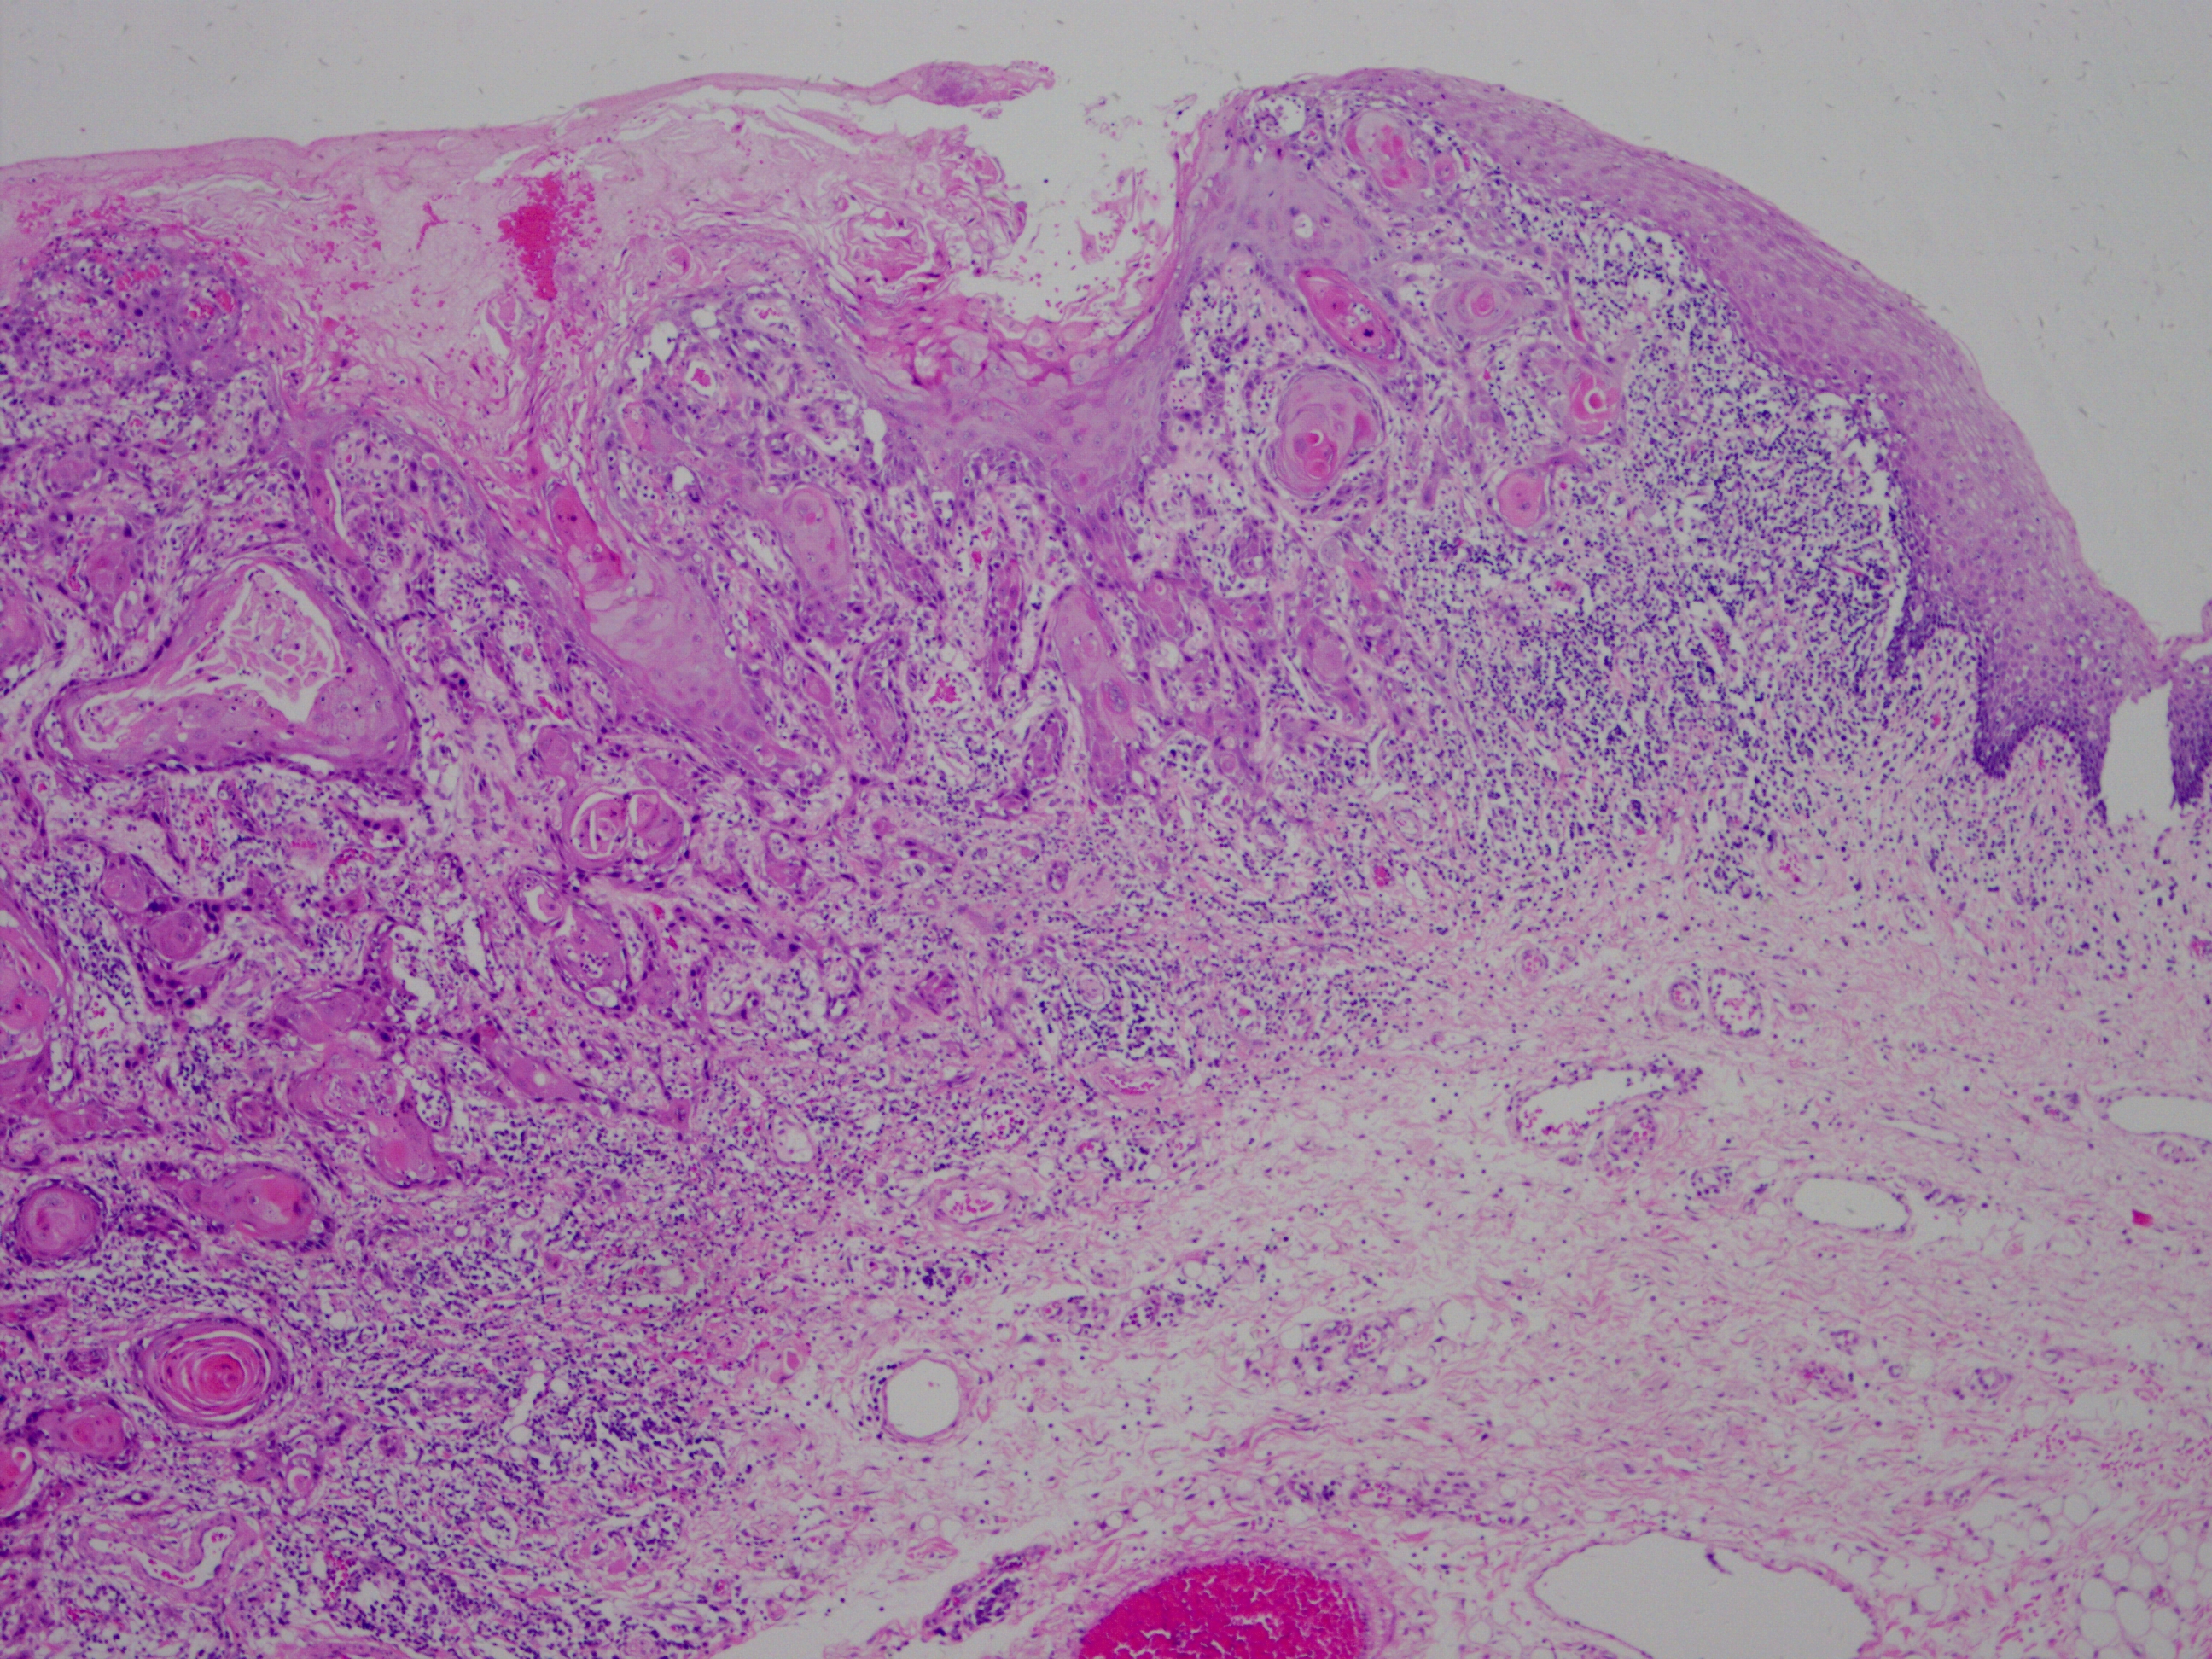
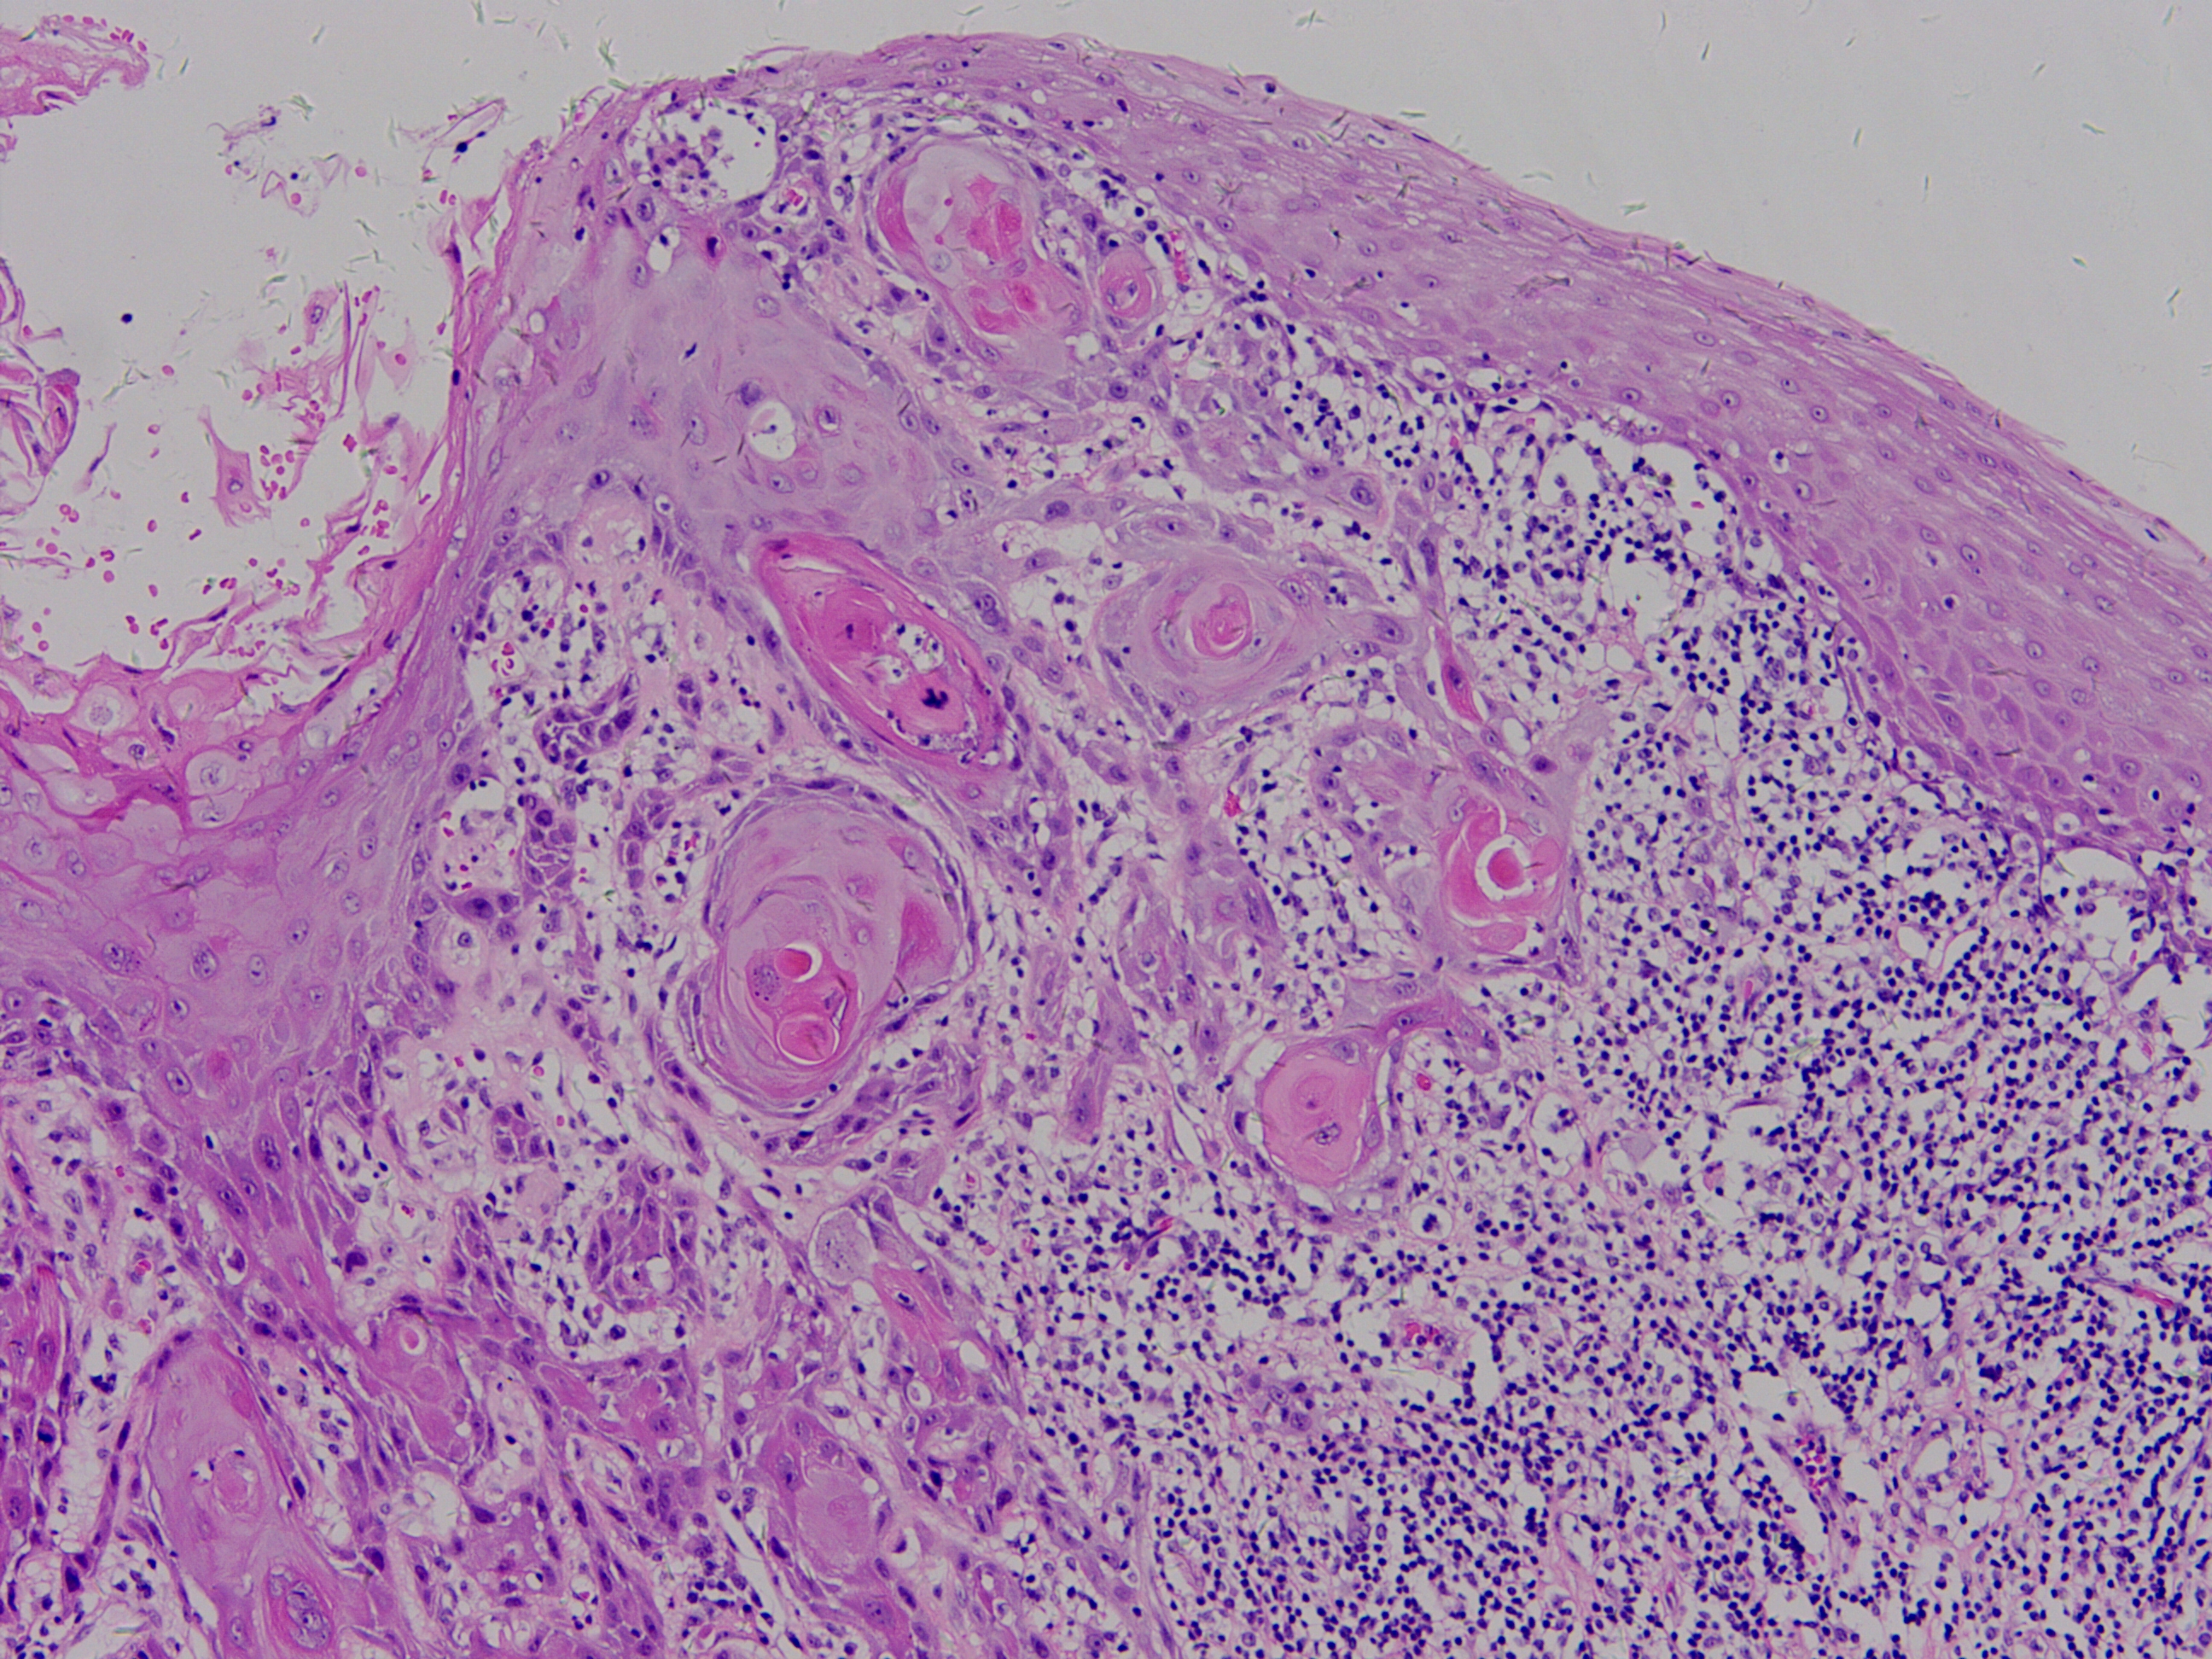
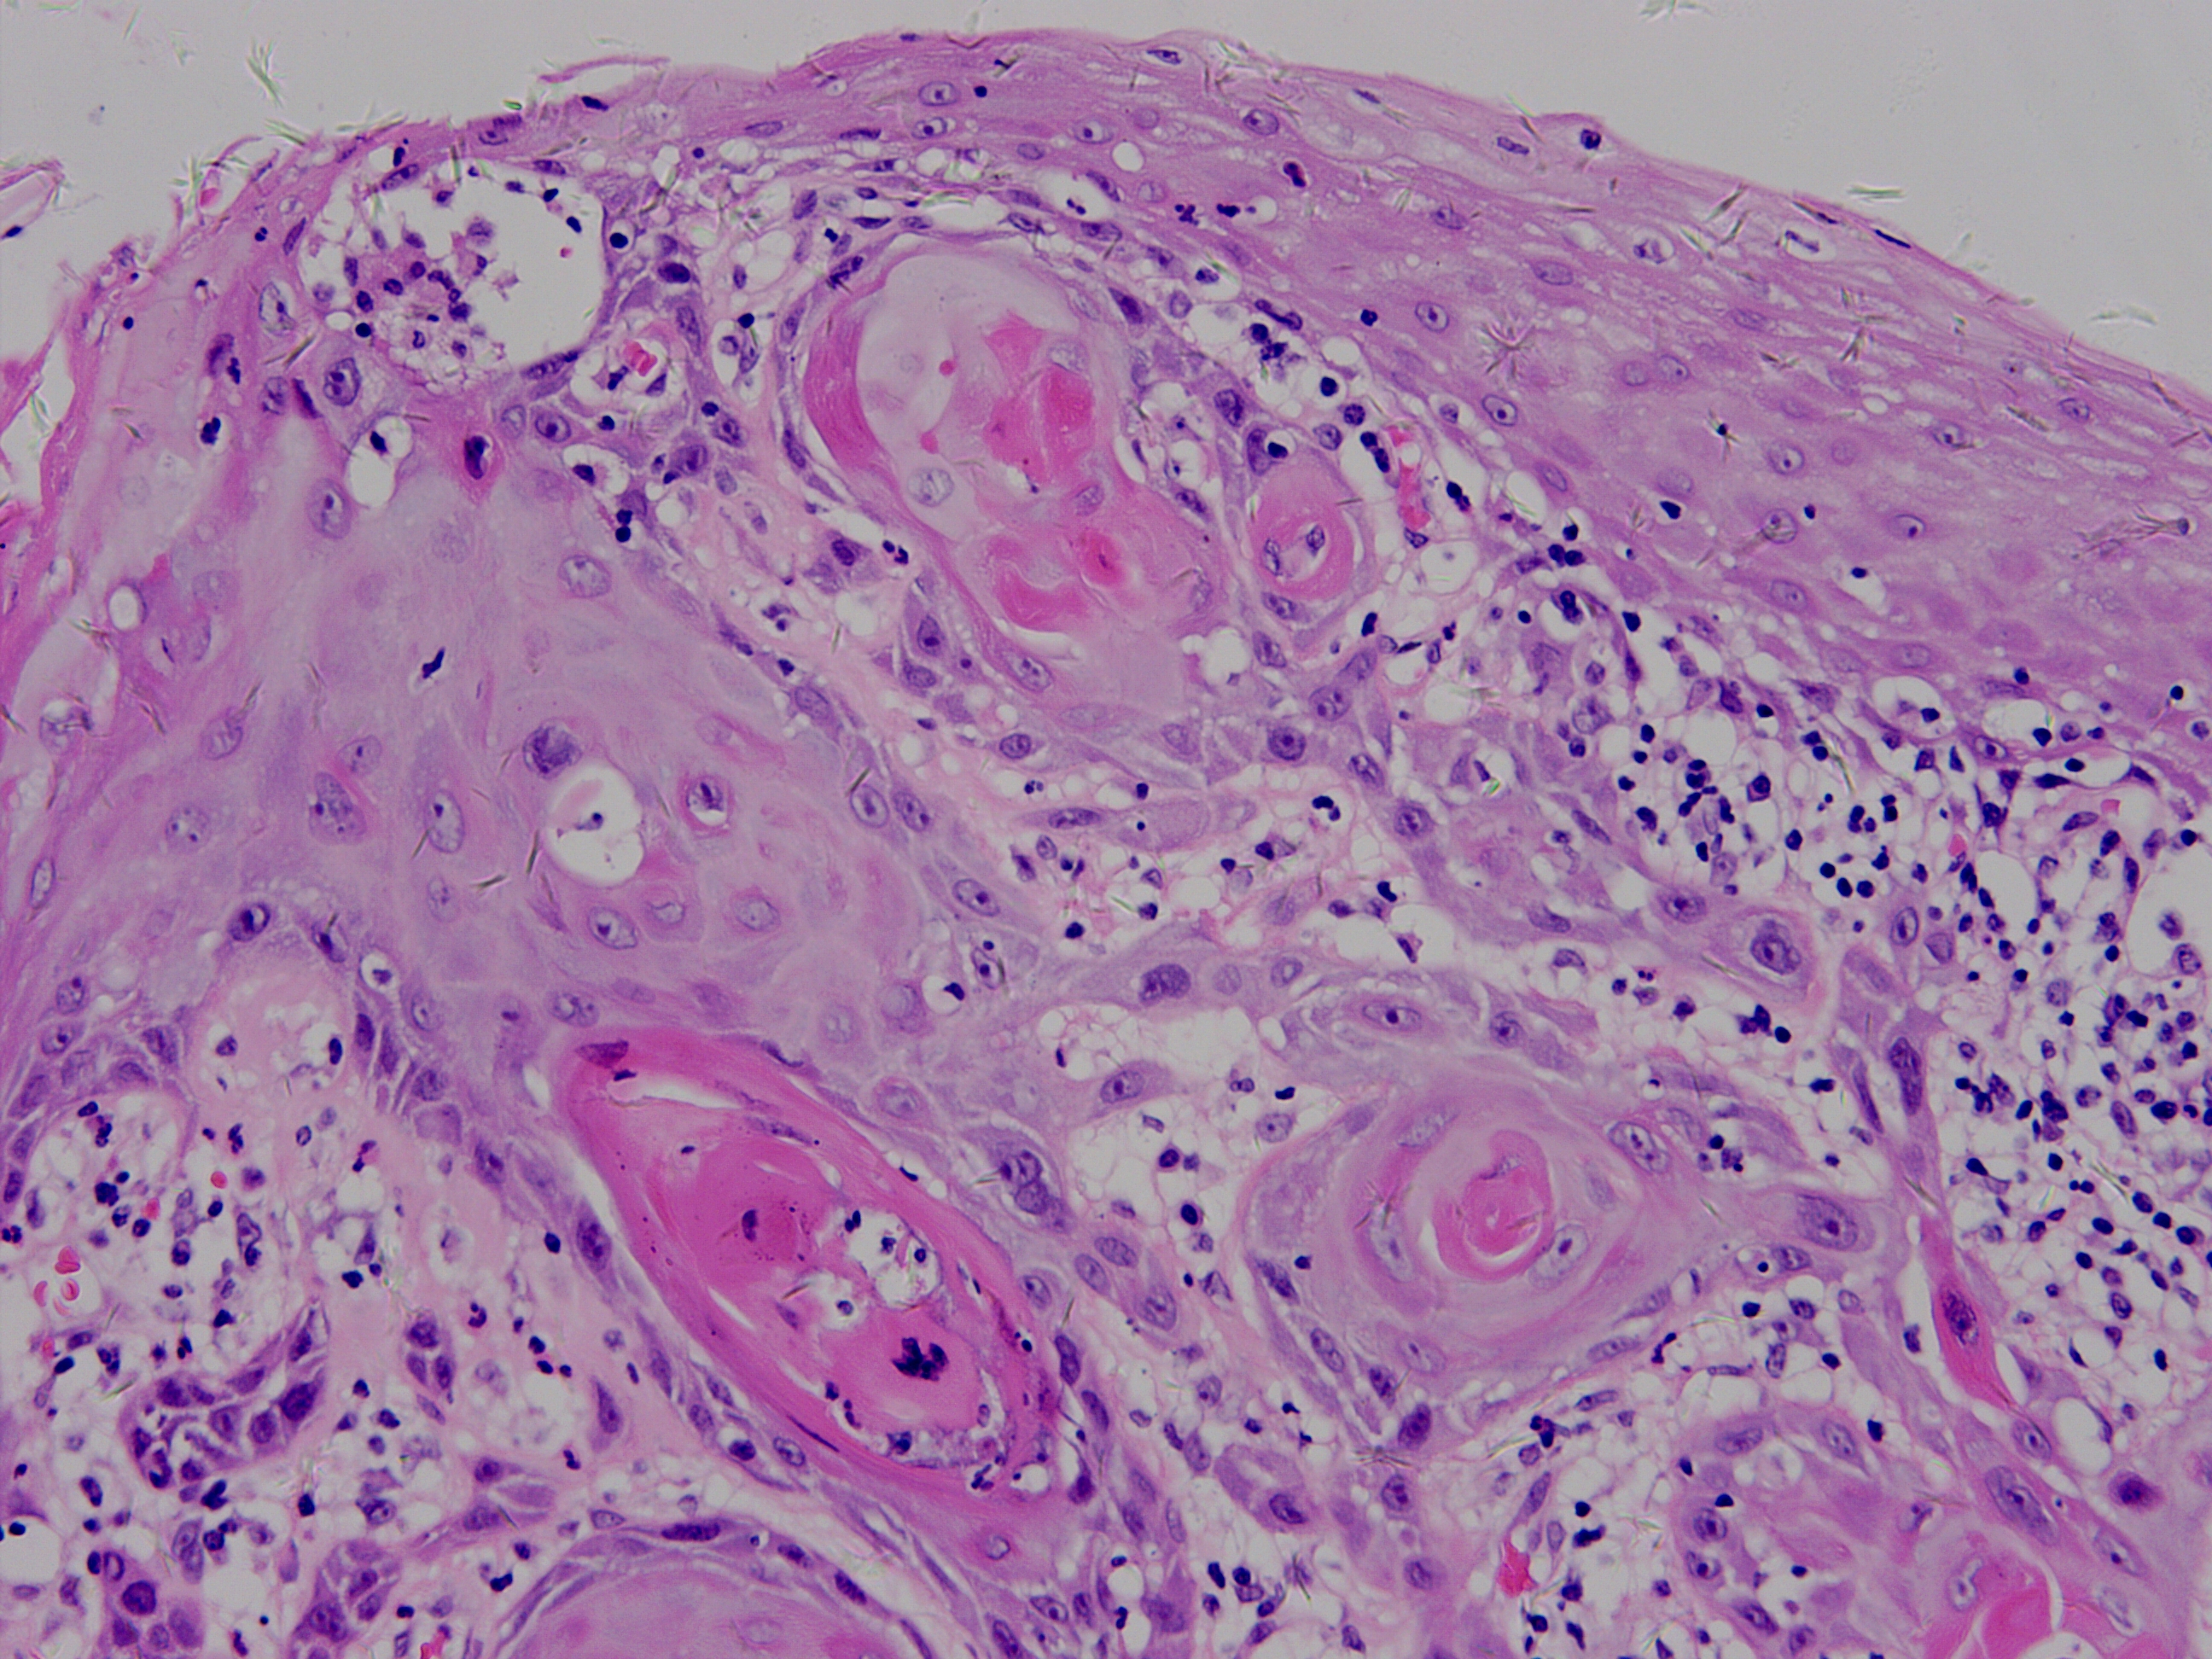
Light microscopy, hematoxylin and eosin stain, tissue from the tongue. In view is the tumor at original magnifications of x40, x100 and x200, in that order.
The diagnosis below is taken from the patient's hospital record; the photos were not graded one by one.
The recorded diagnosis is squamous cell carcinoma (SCC), moderately differentiated.